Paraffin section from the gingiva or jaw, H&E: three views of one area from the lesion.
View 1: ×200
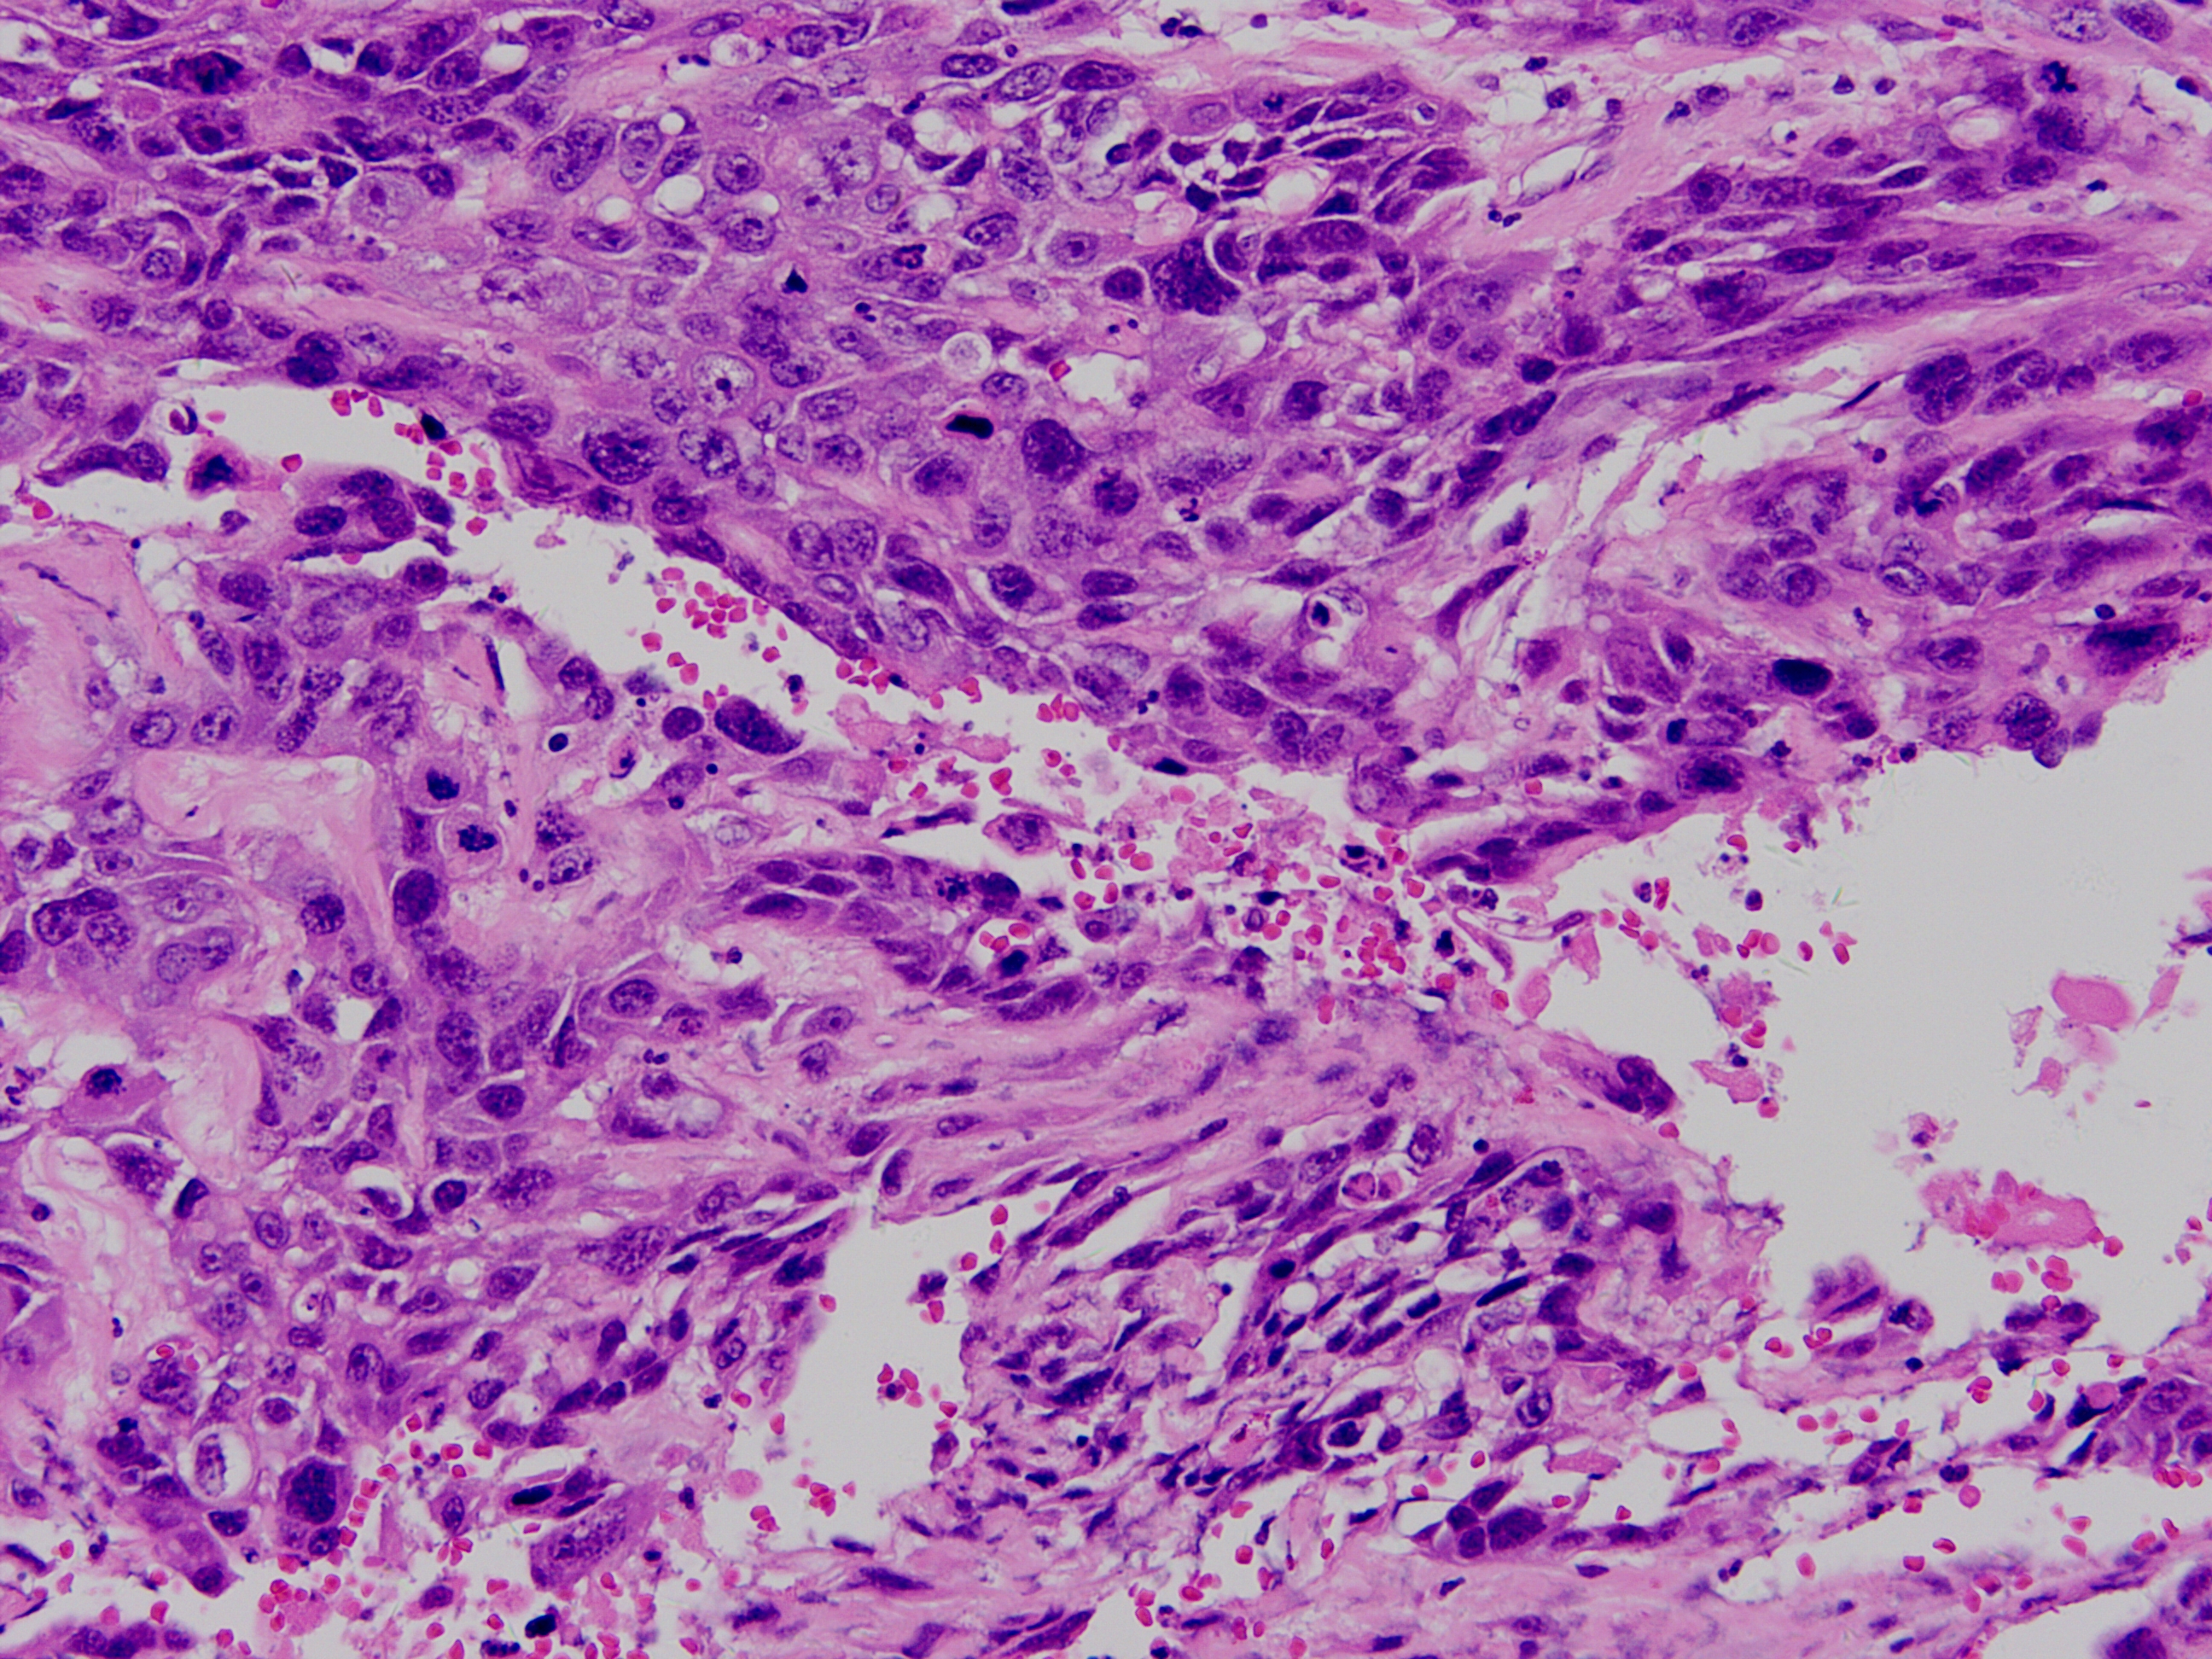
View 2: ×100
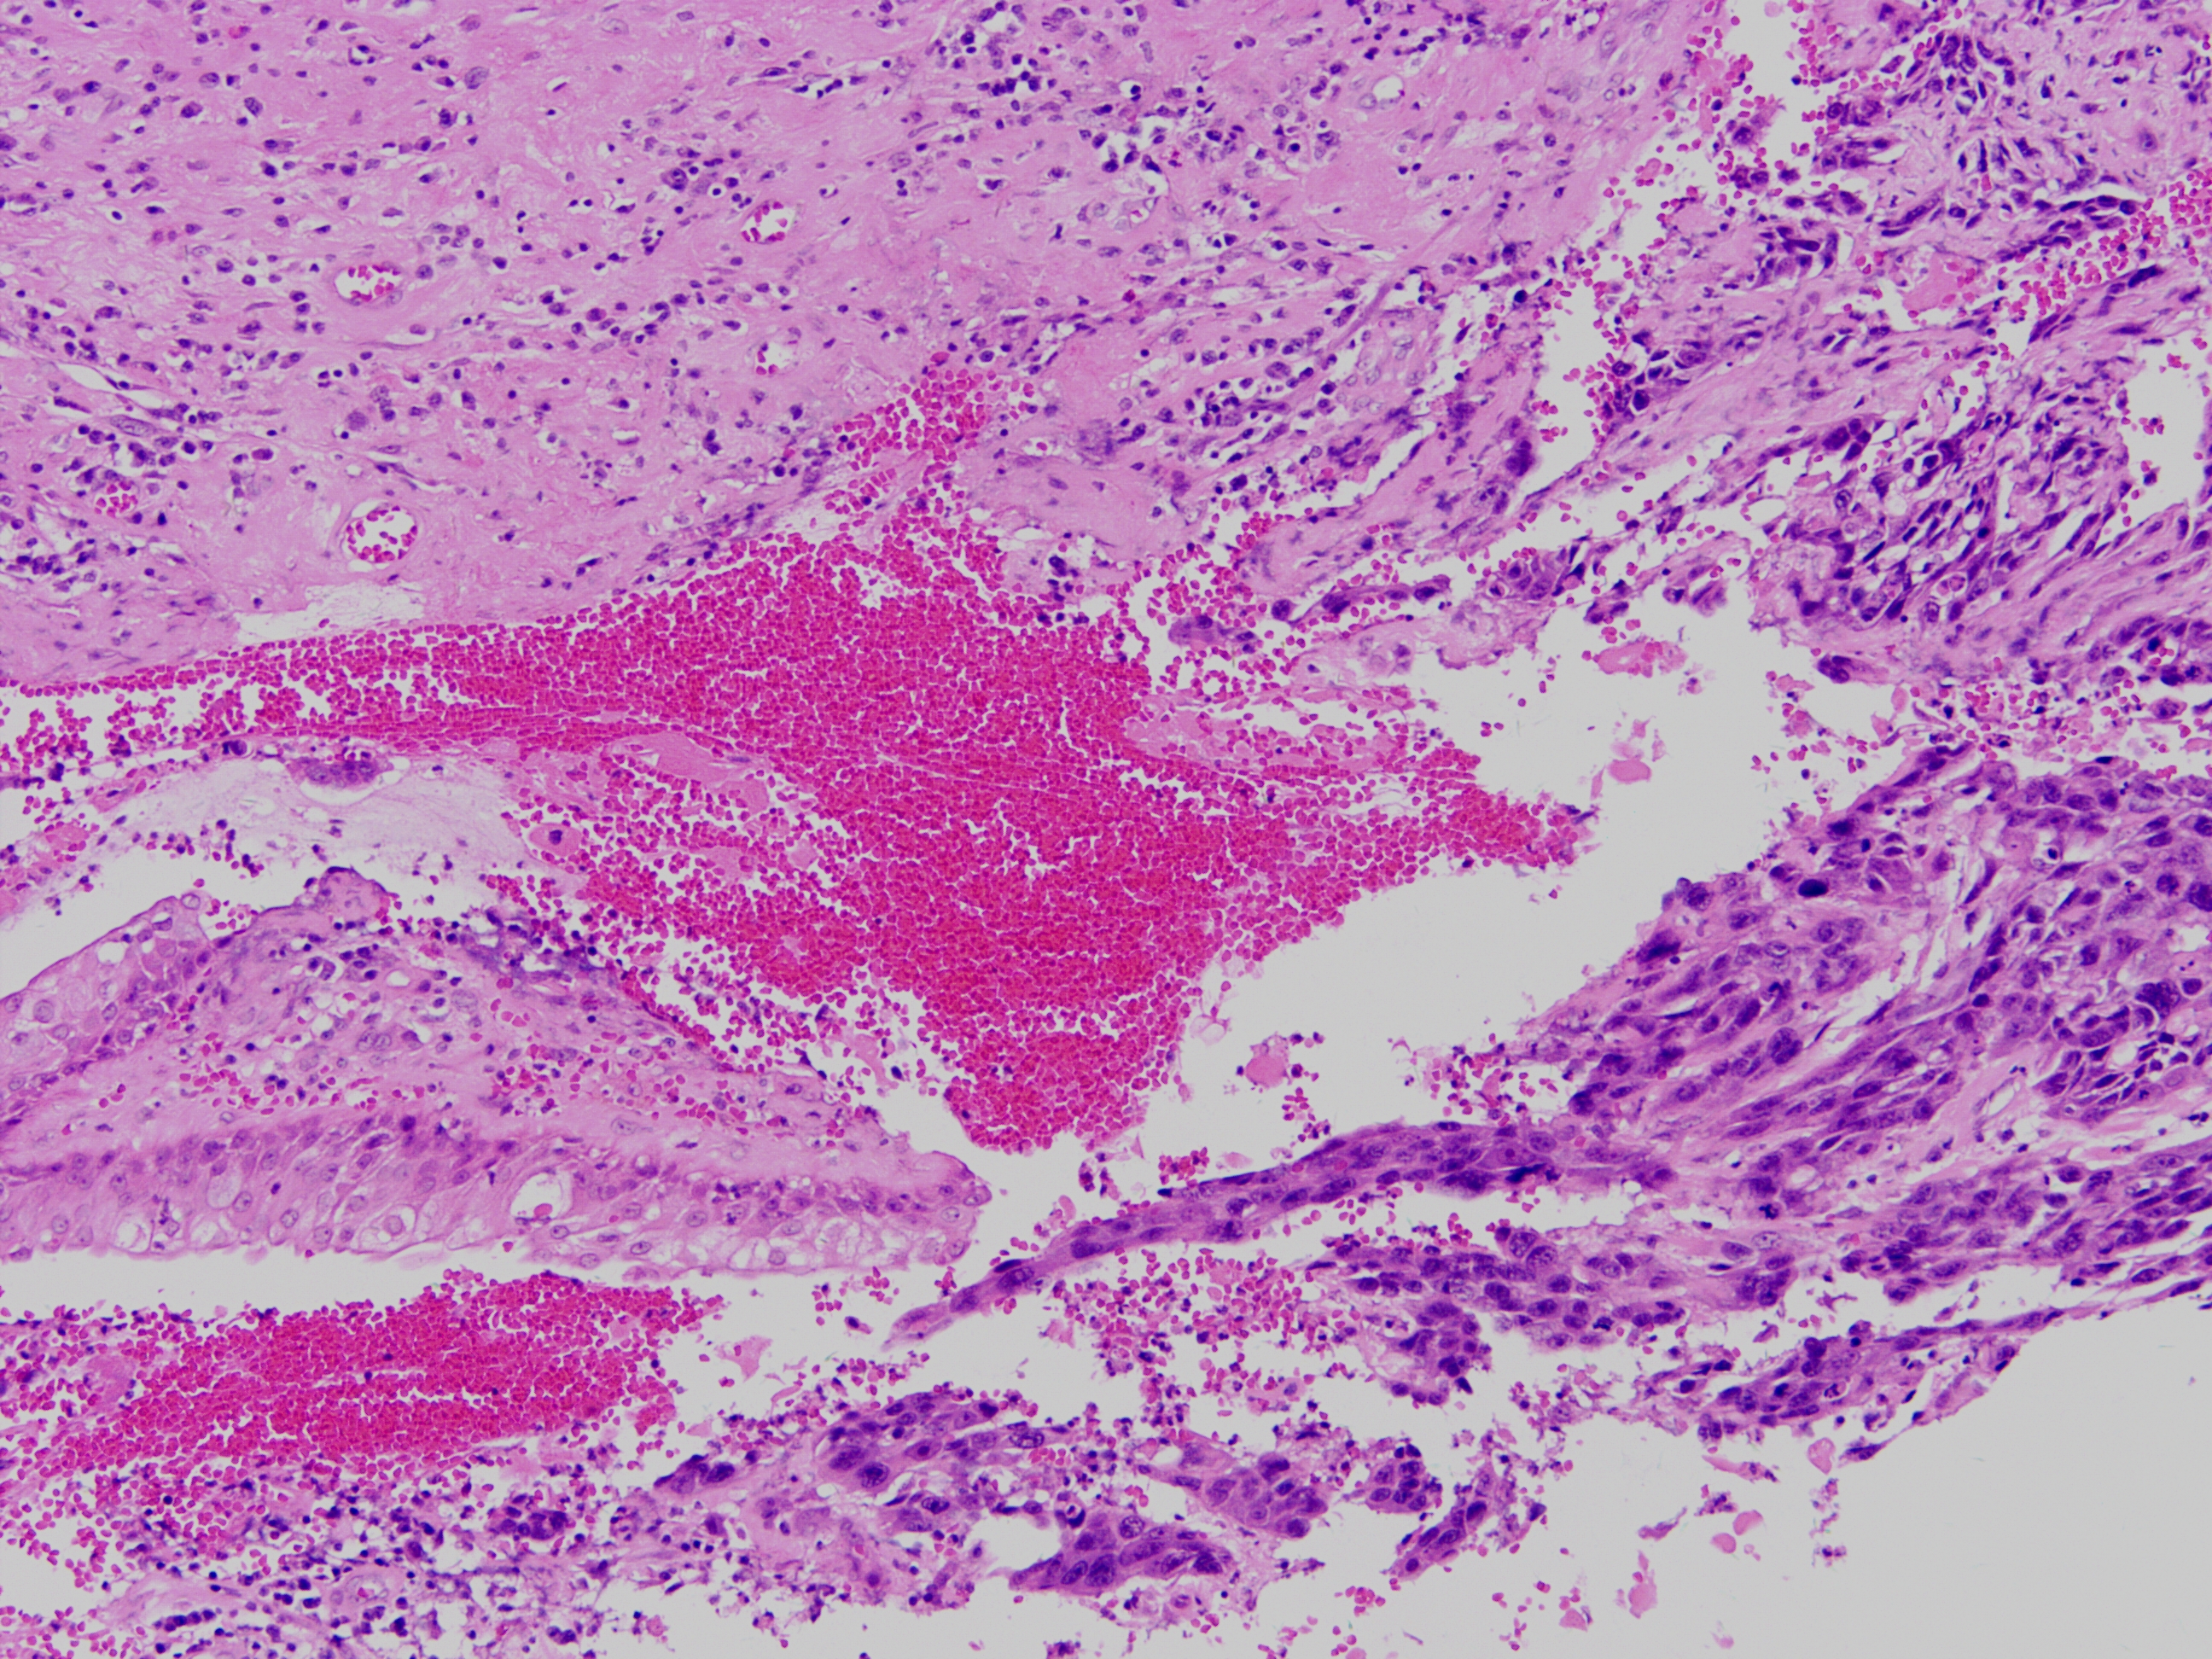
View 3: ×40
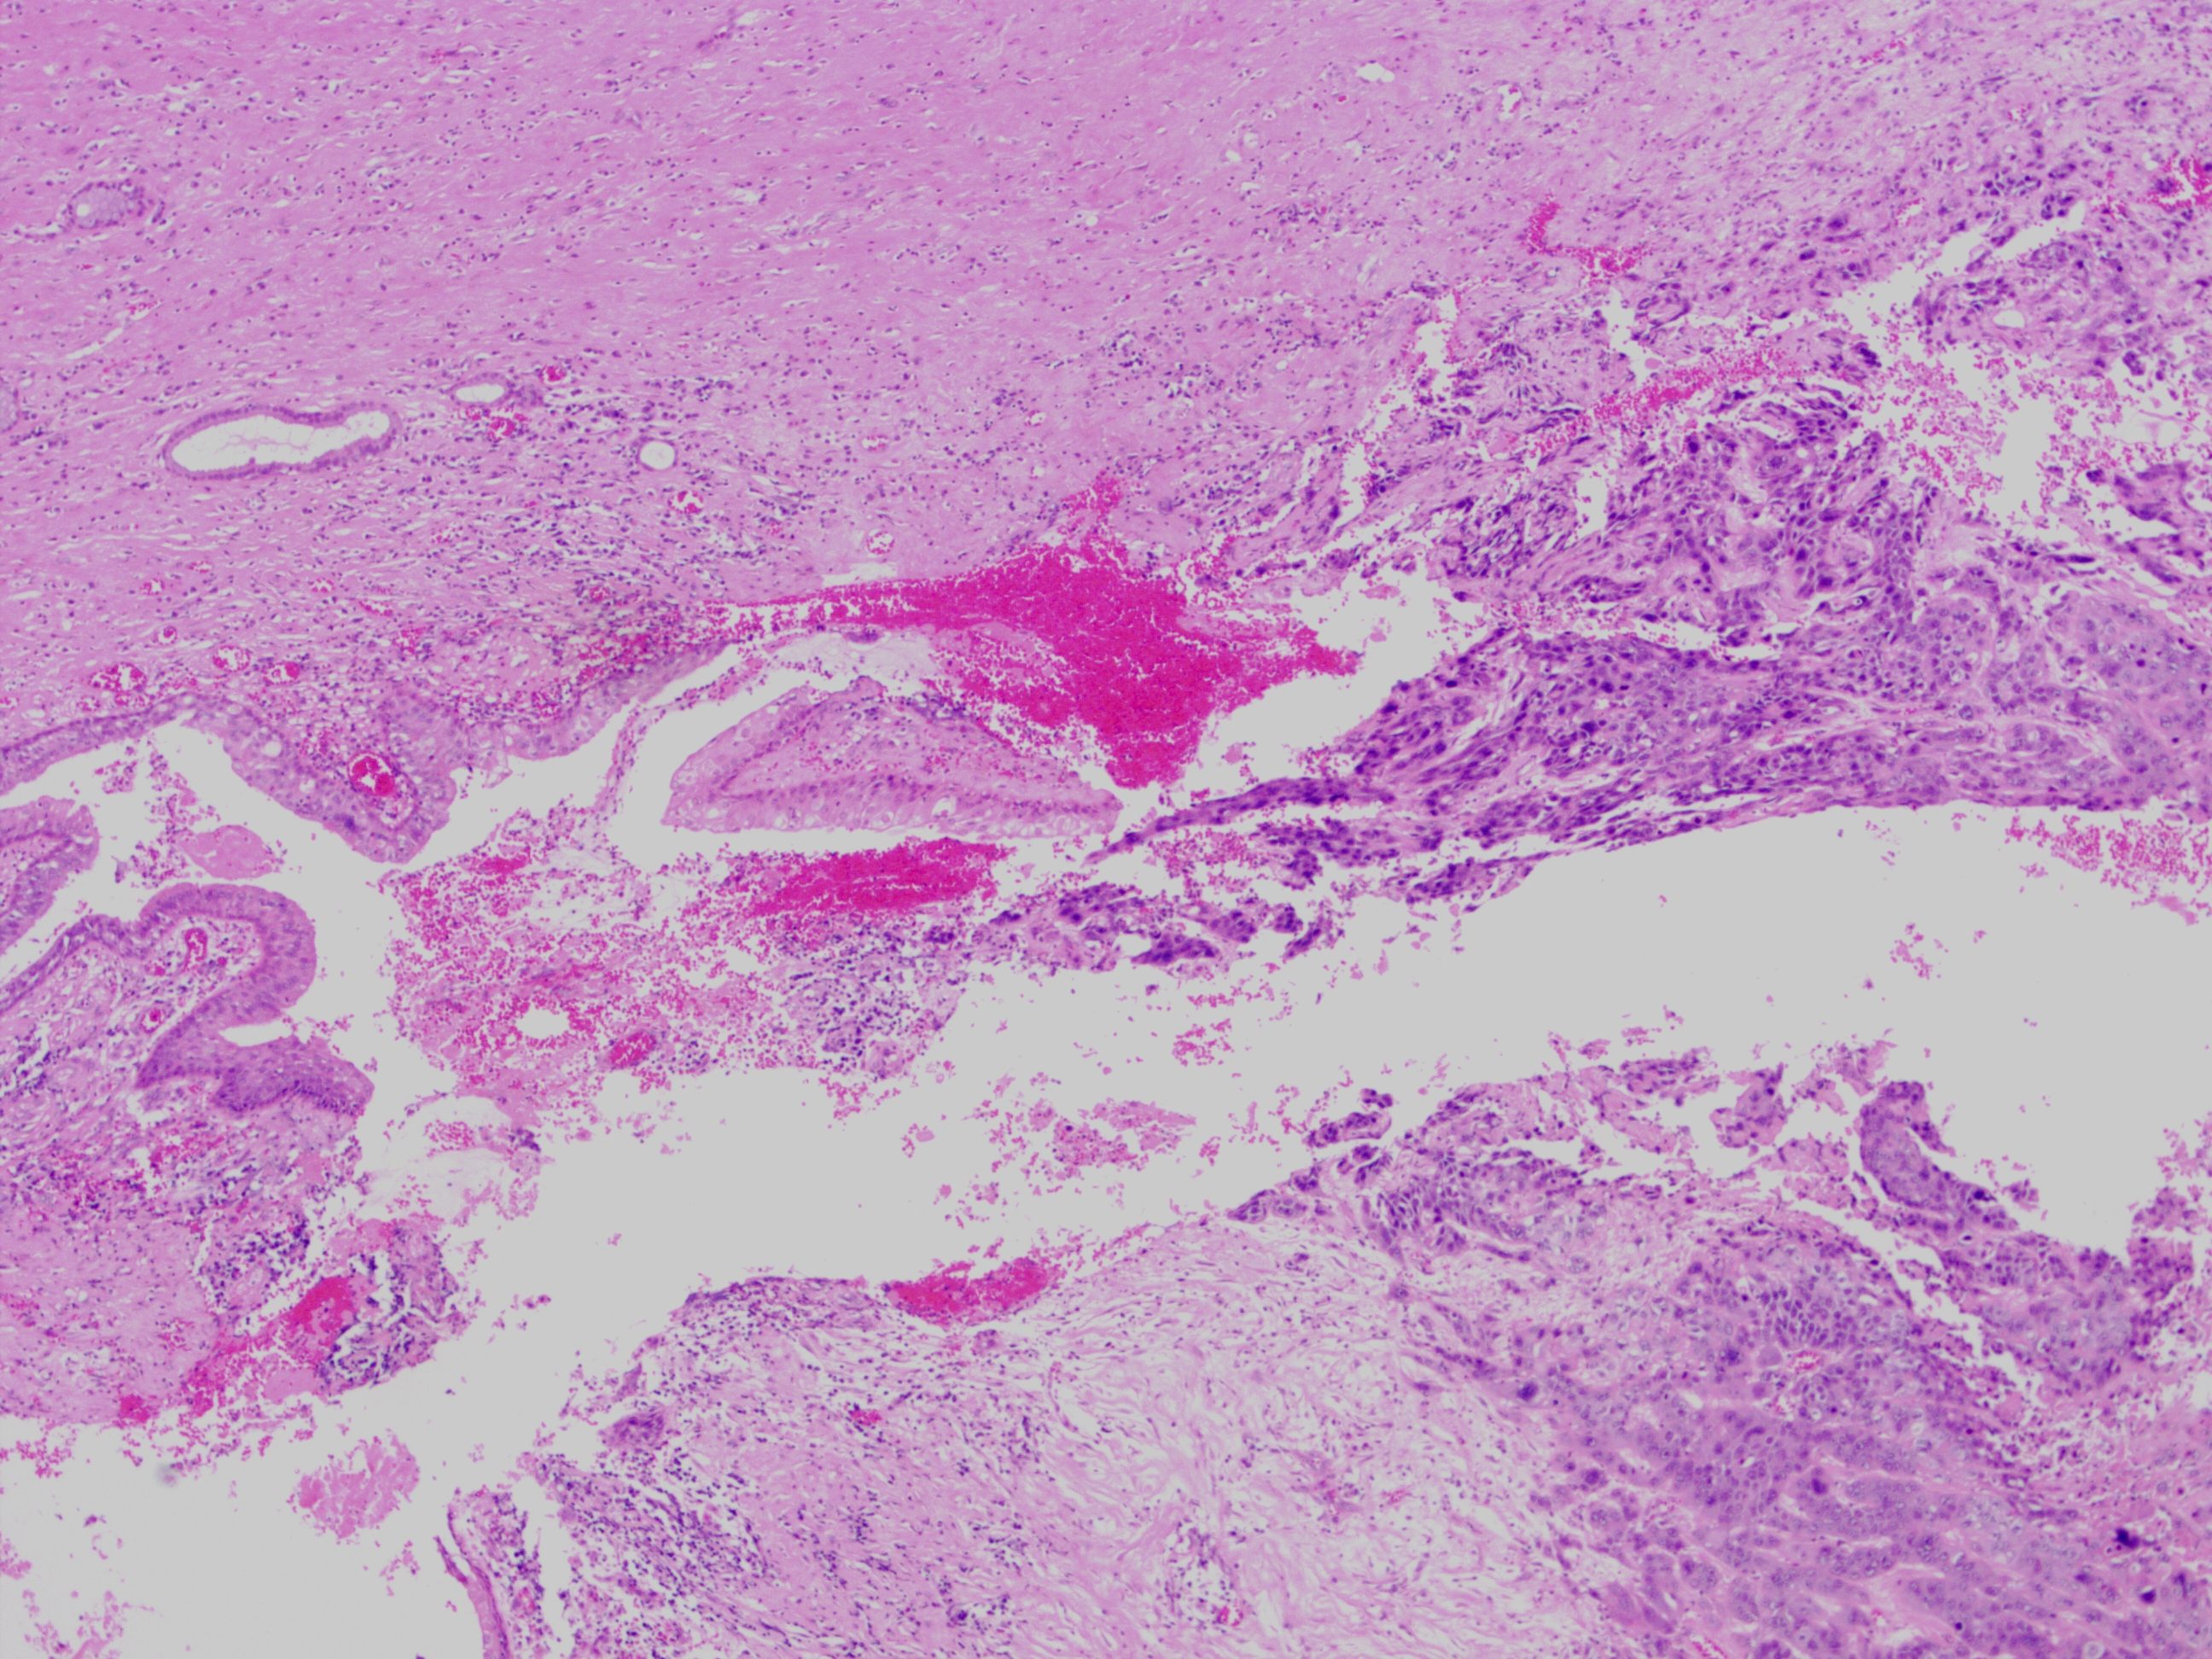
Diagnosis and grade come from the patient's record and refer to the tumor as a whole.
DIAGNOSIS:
Squamous cell carcinoma (SCC), poorly differentiated.